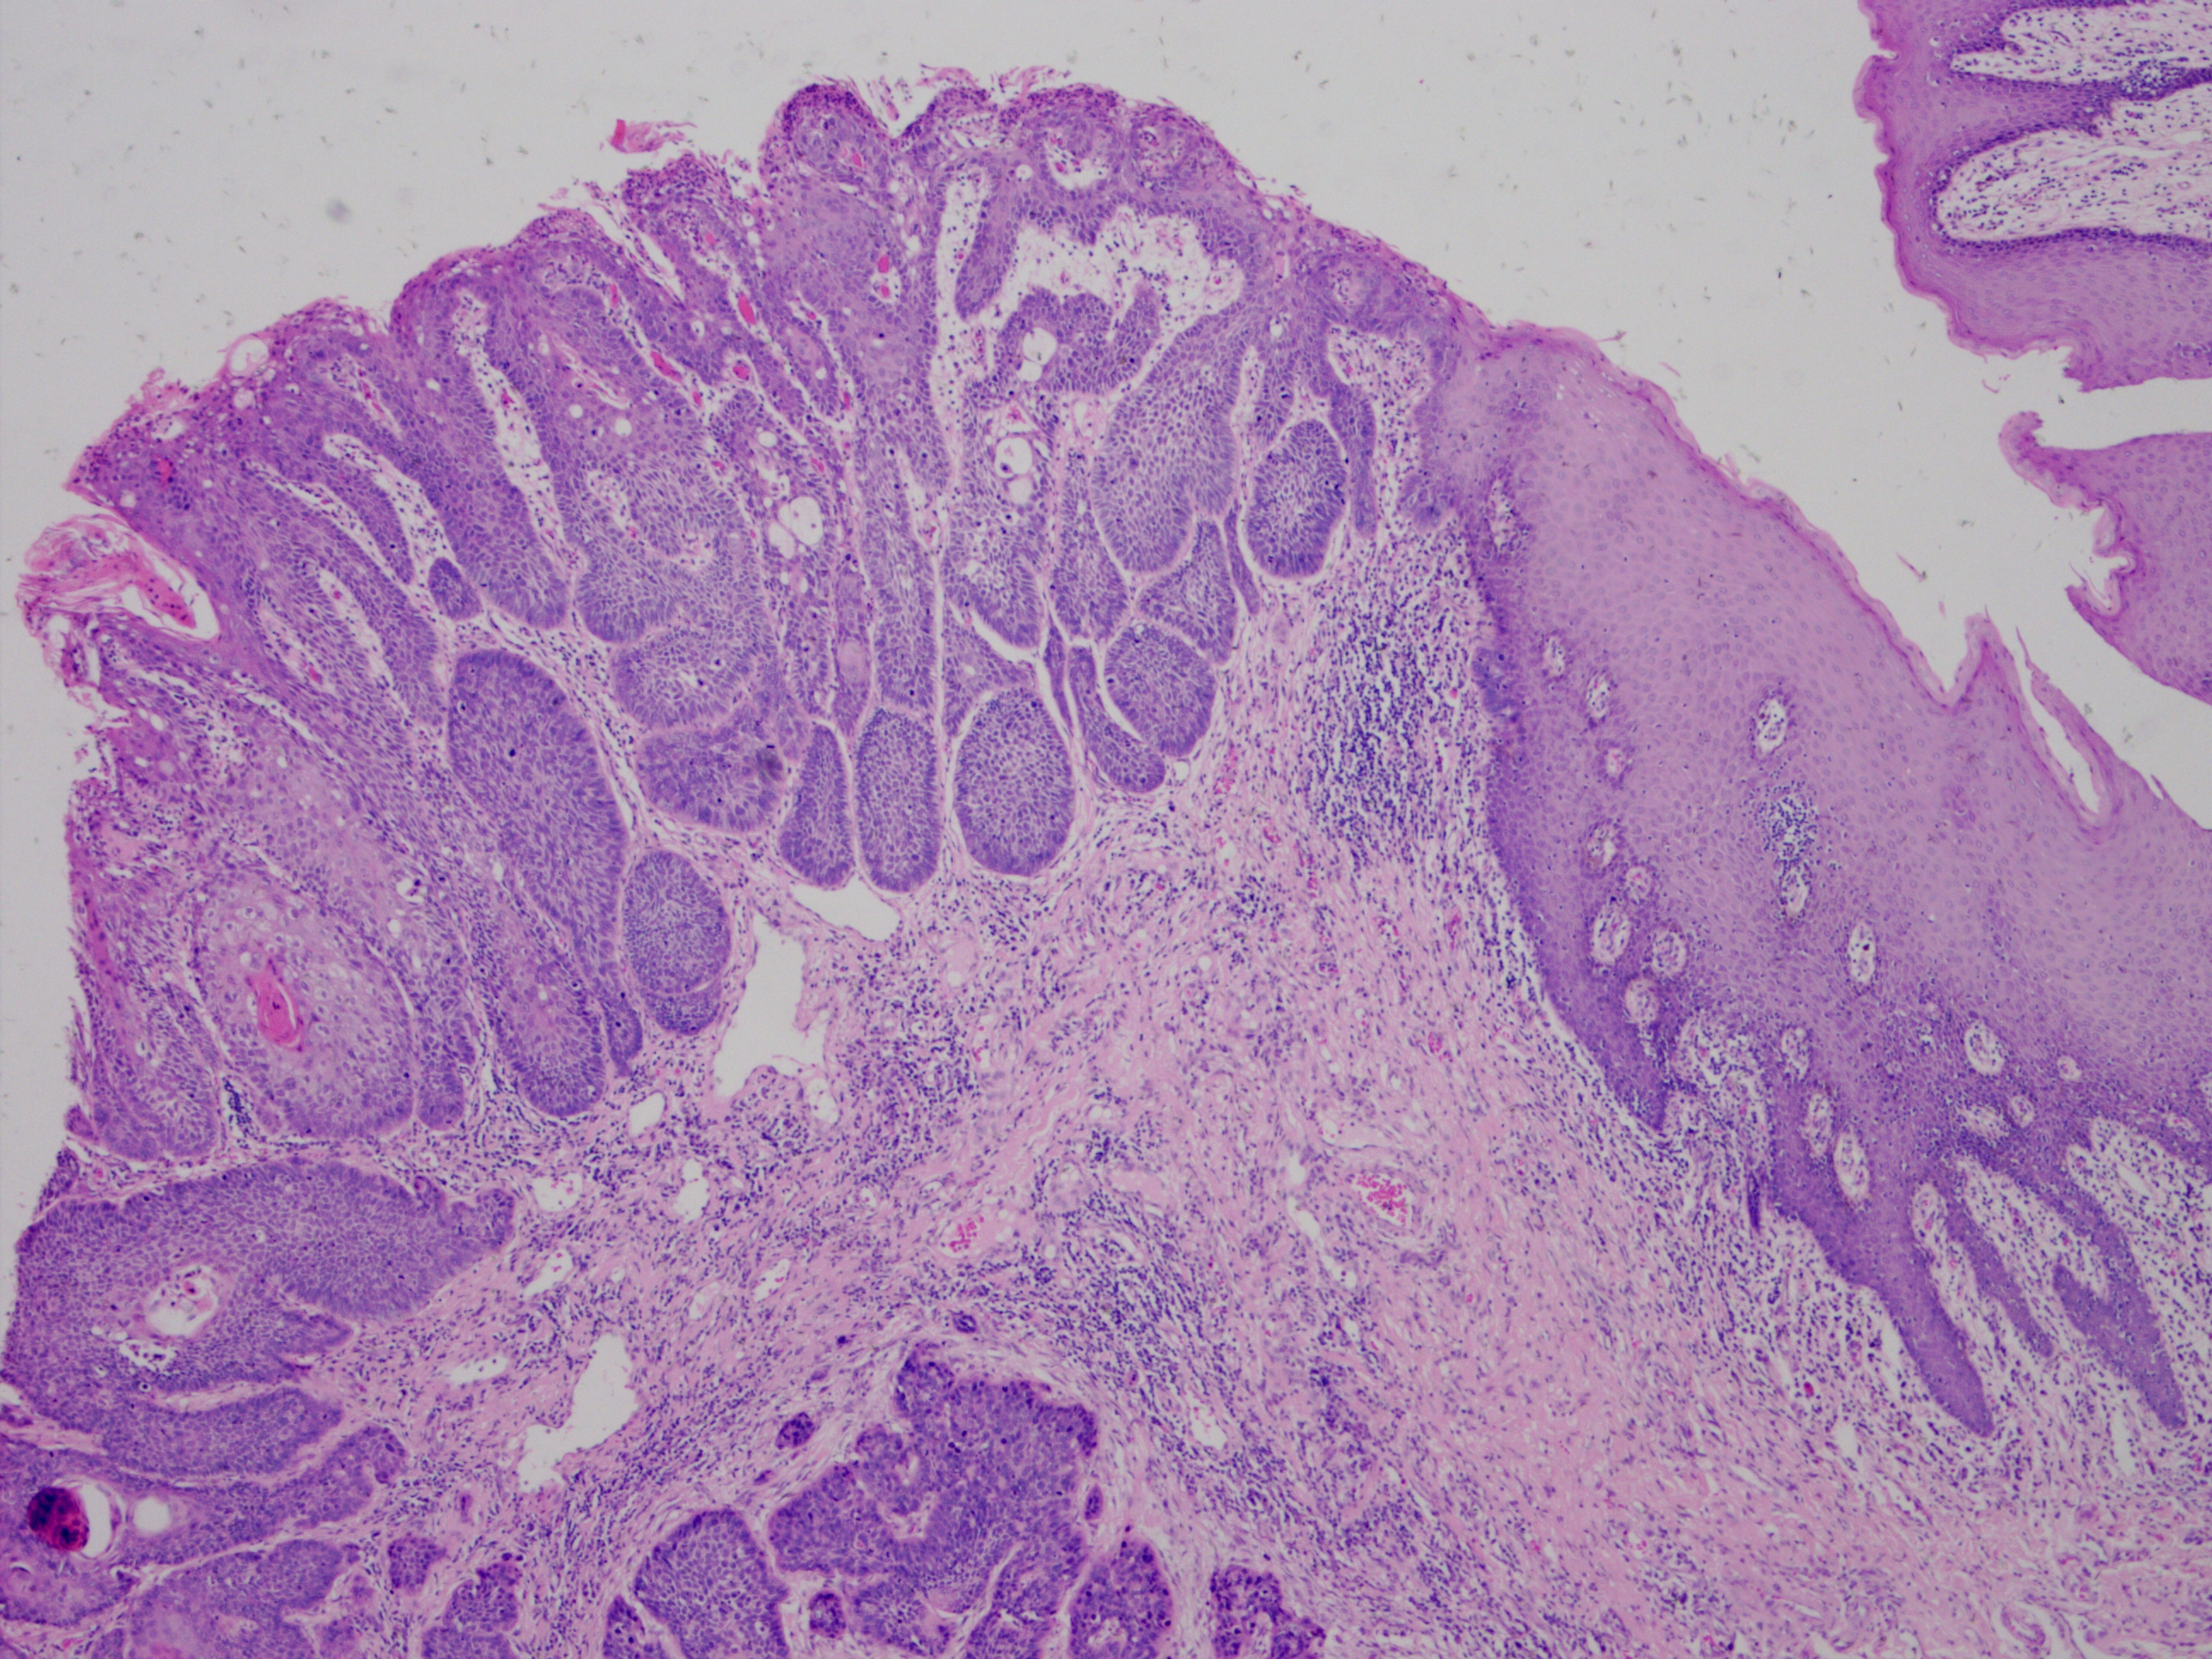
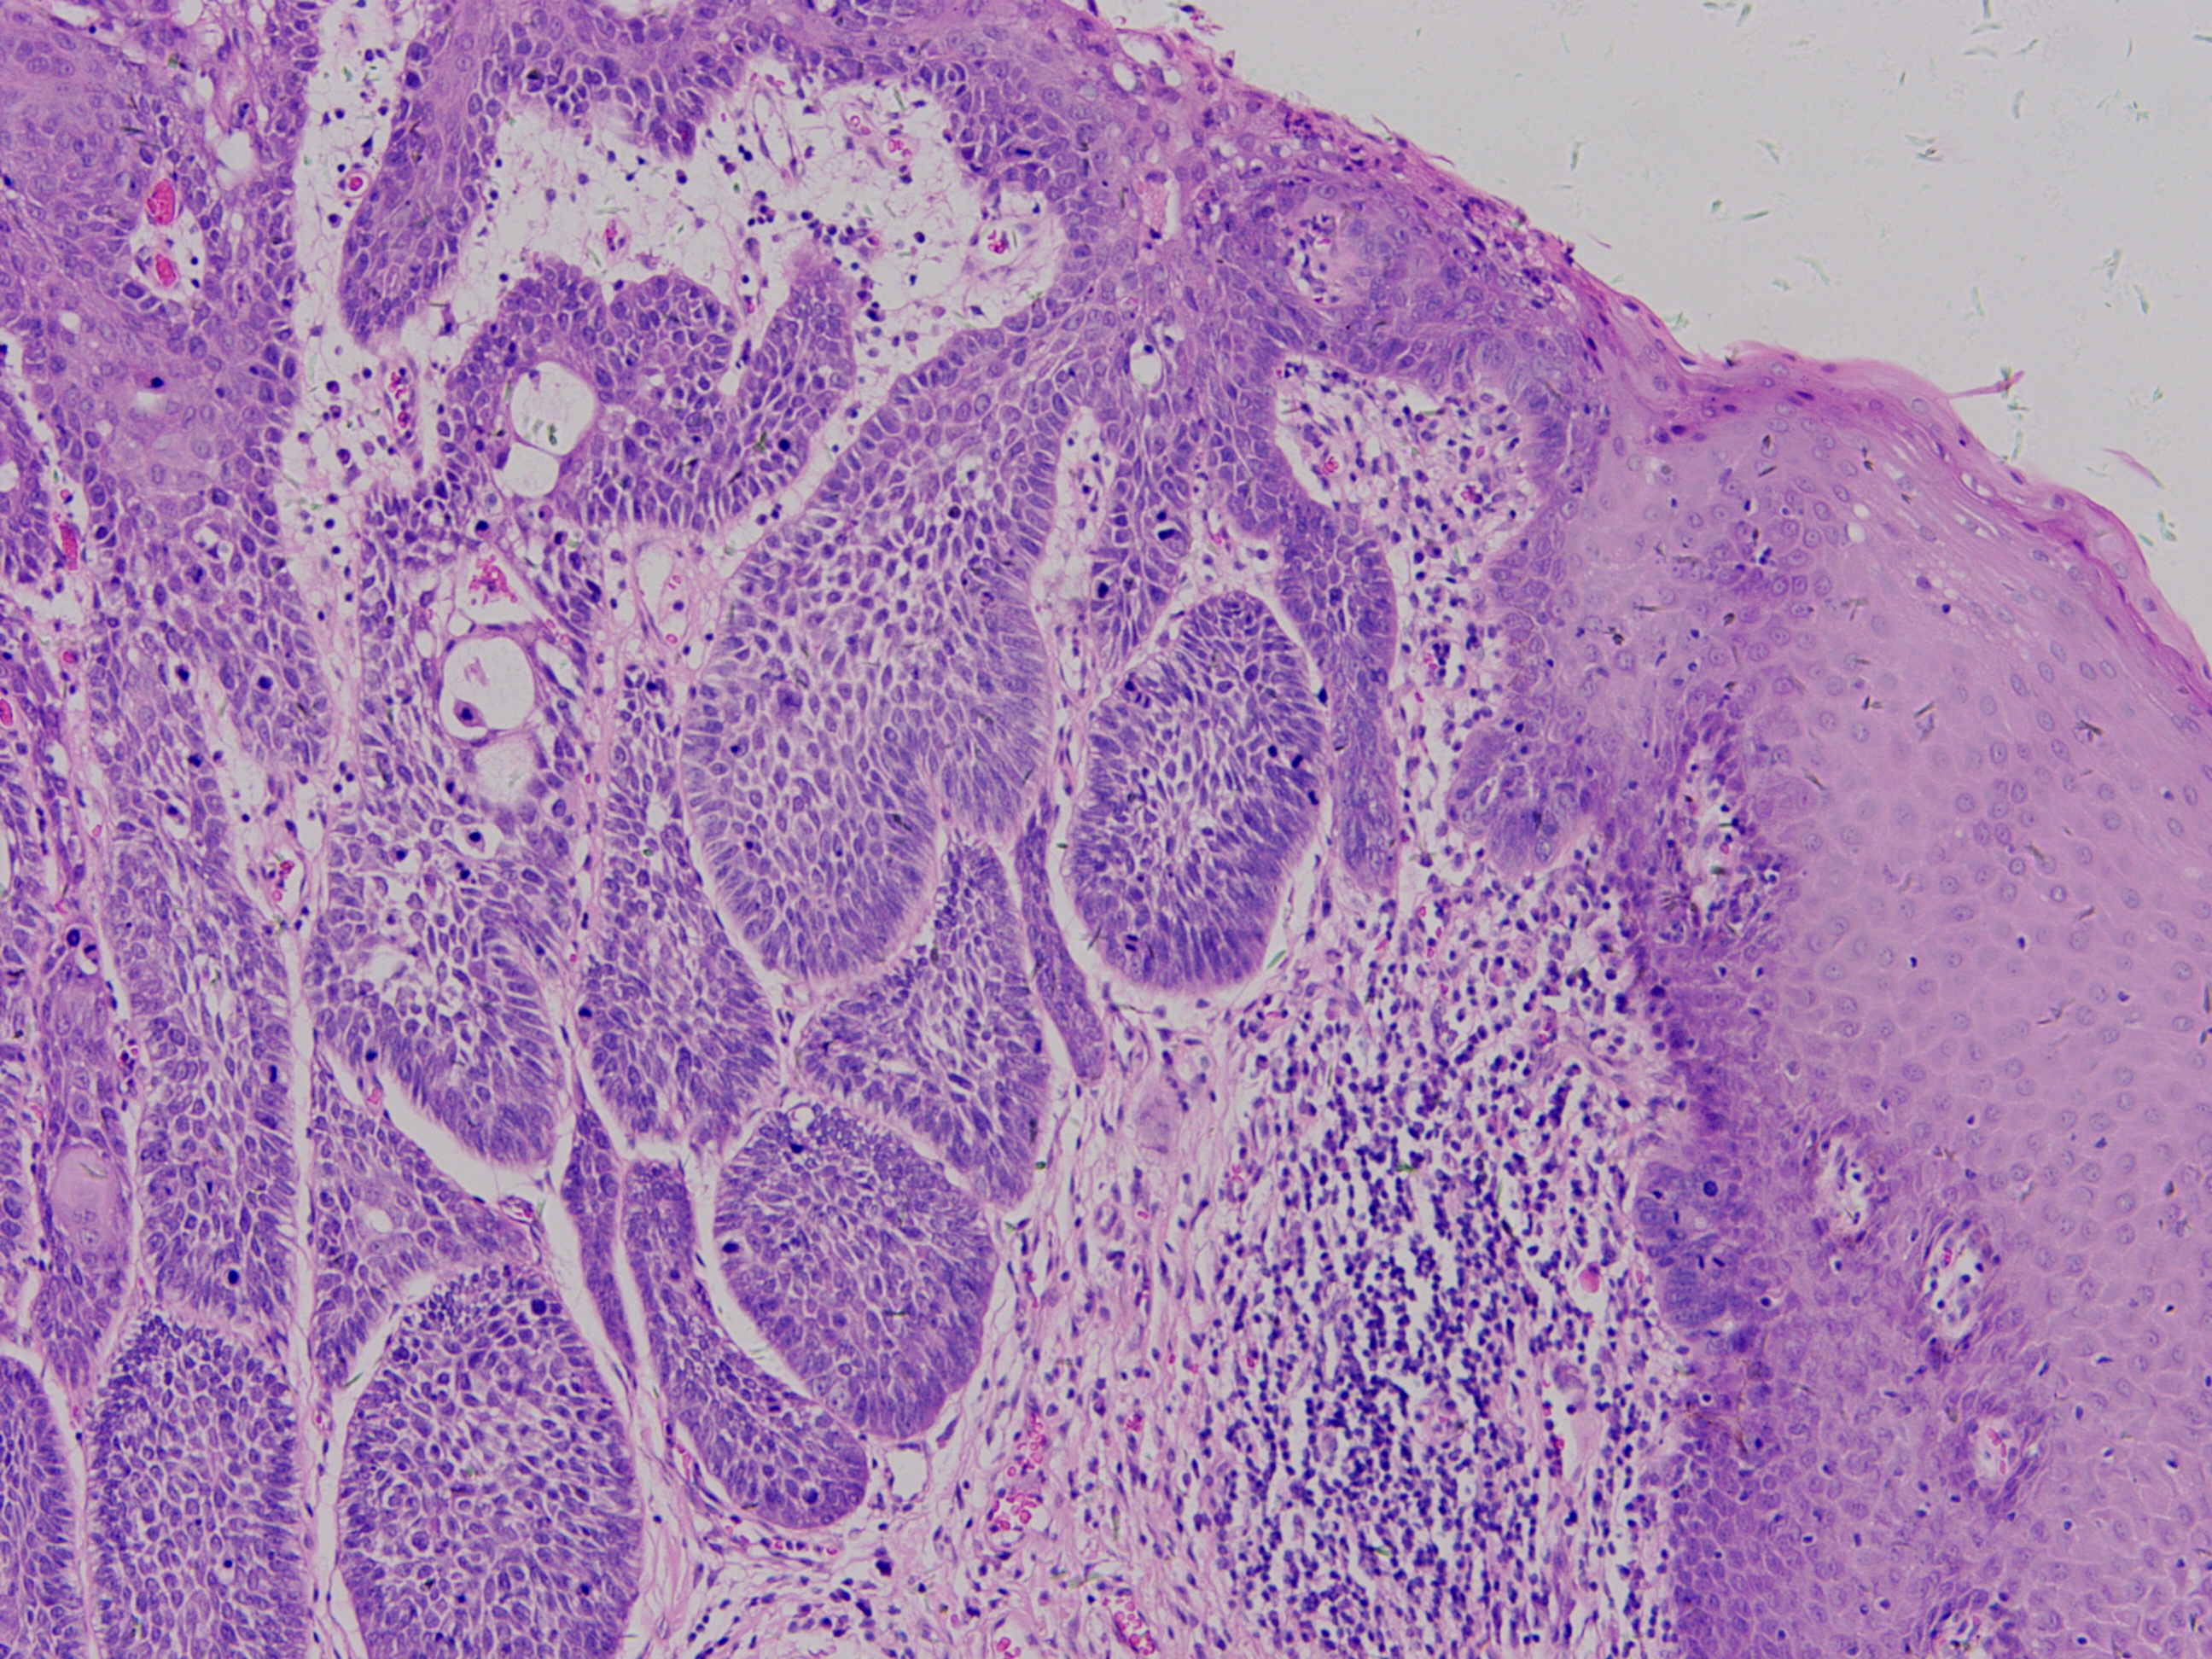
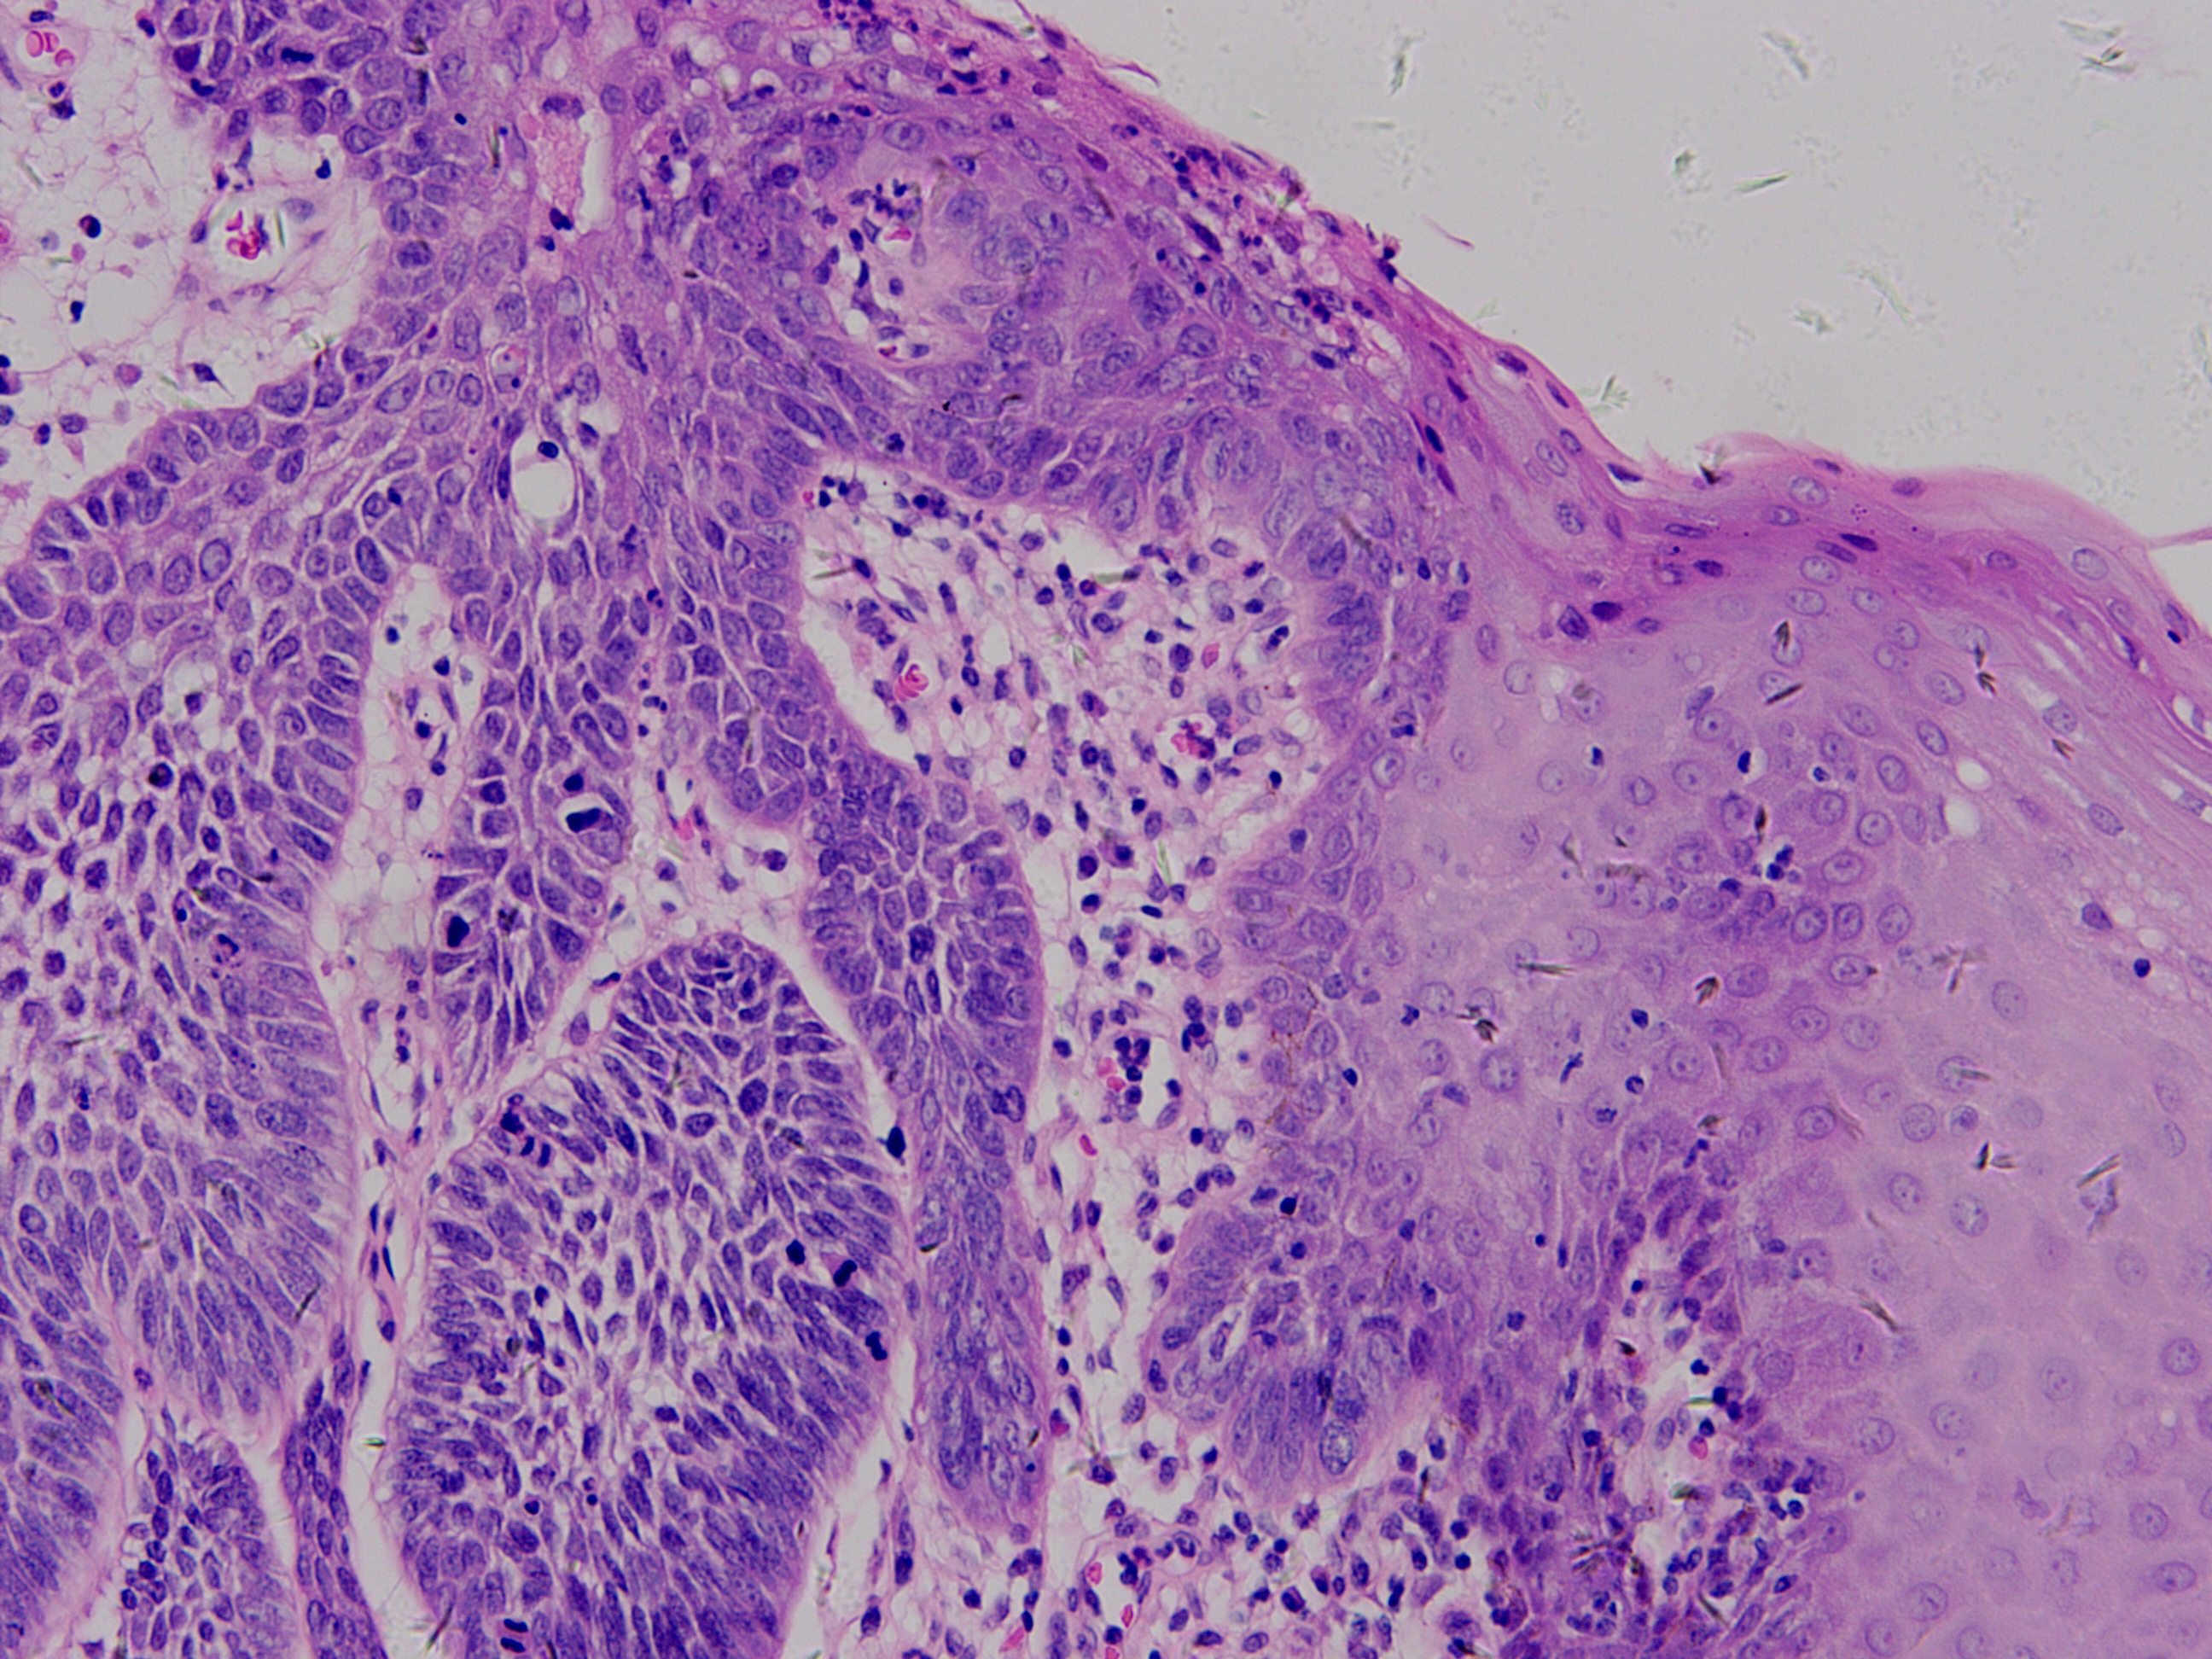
Formalin-fixed, paraffin-embedded tissue from the floor of the mouth, stained with H&E; three views of one area from the lesion with objectives of 4×, 10× and 20×, in that order.
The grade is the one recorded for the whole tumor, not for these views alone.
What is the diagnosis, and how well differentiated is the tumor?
Squamous cell carcinoma, well differentiated.